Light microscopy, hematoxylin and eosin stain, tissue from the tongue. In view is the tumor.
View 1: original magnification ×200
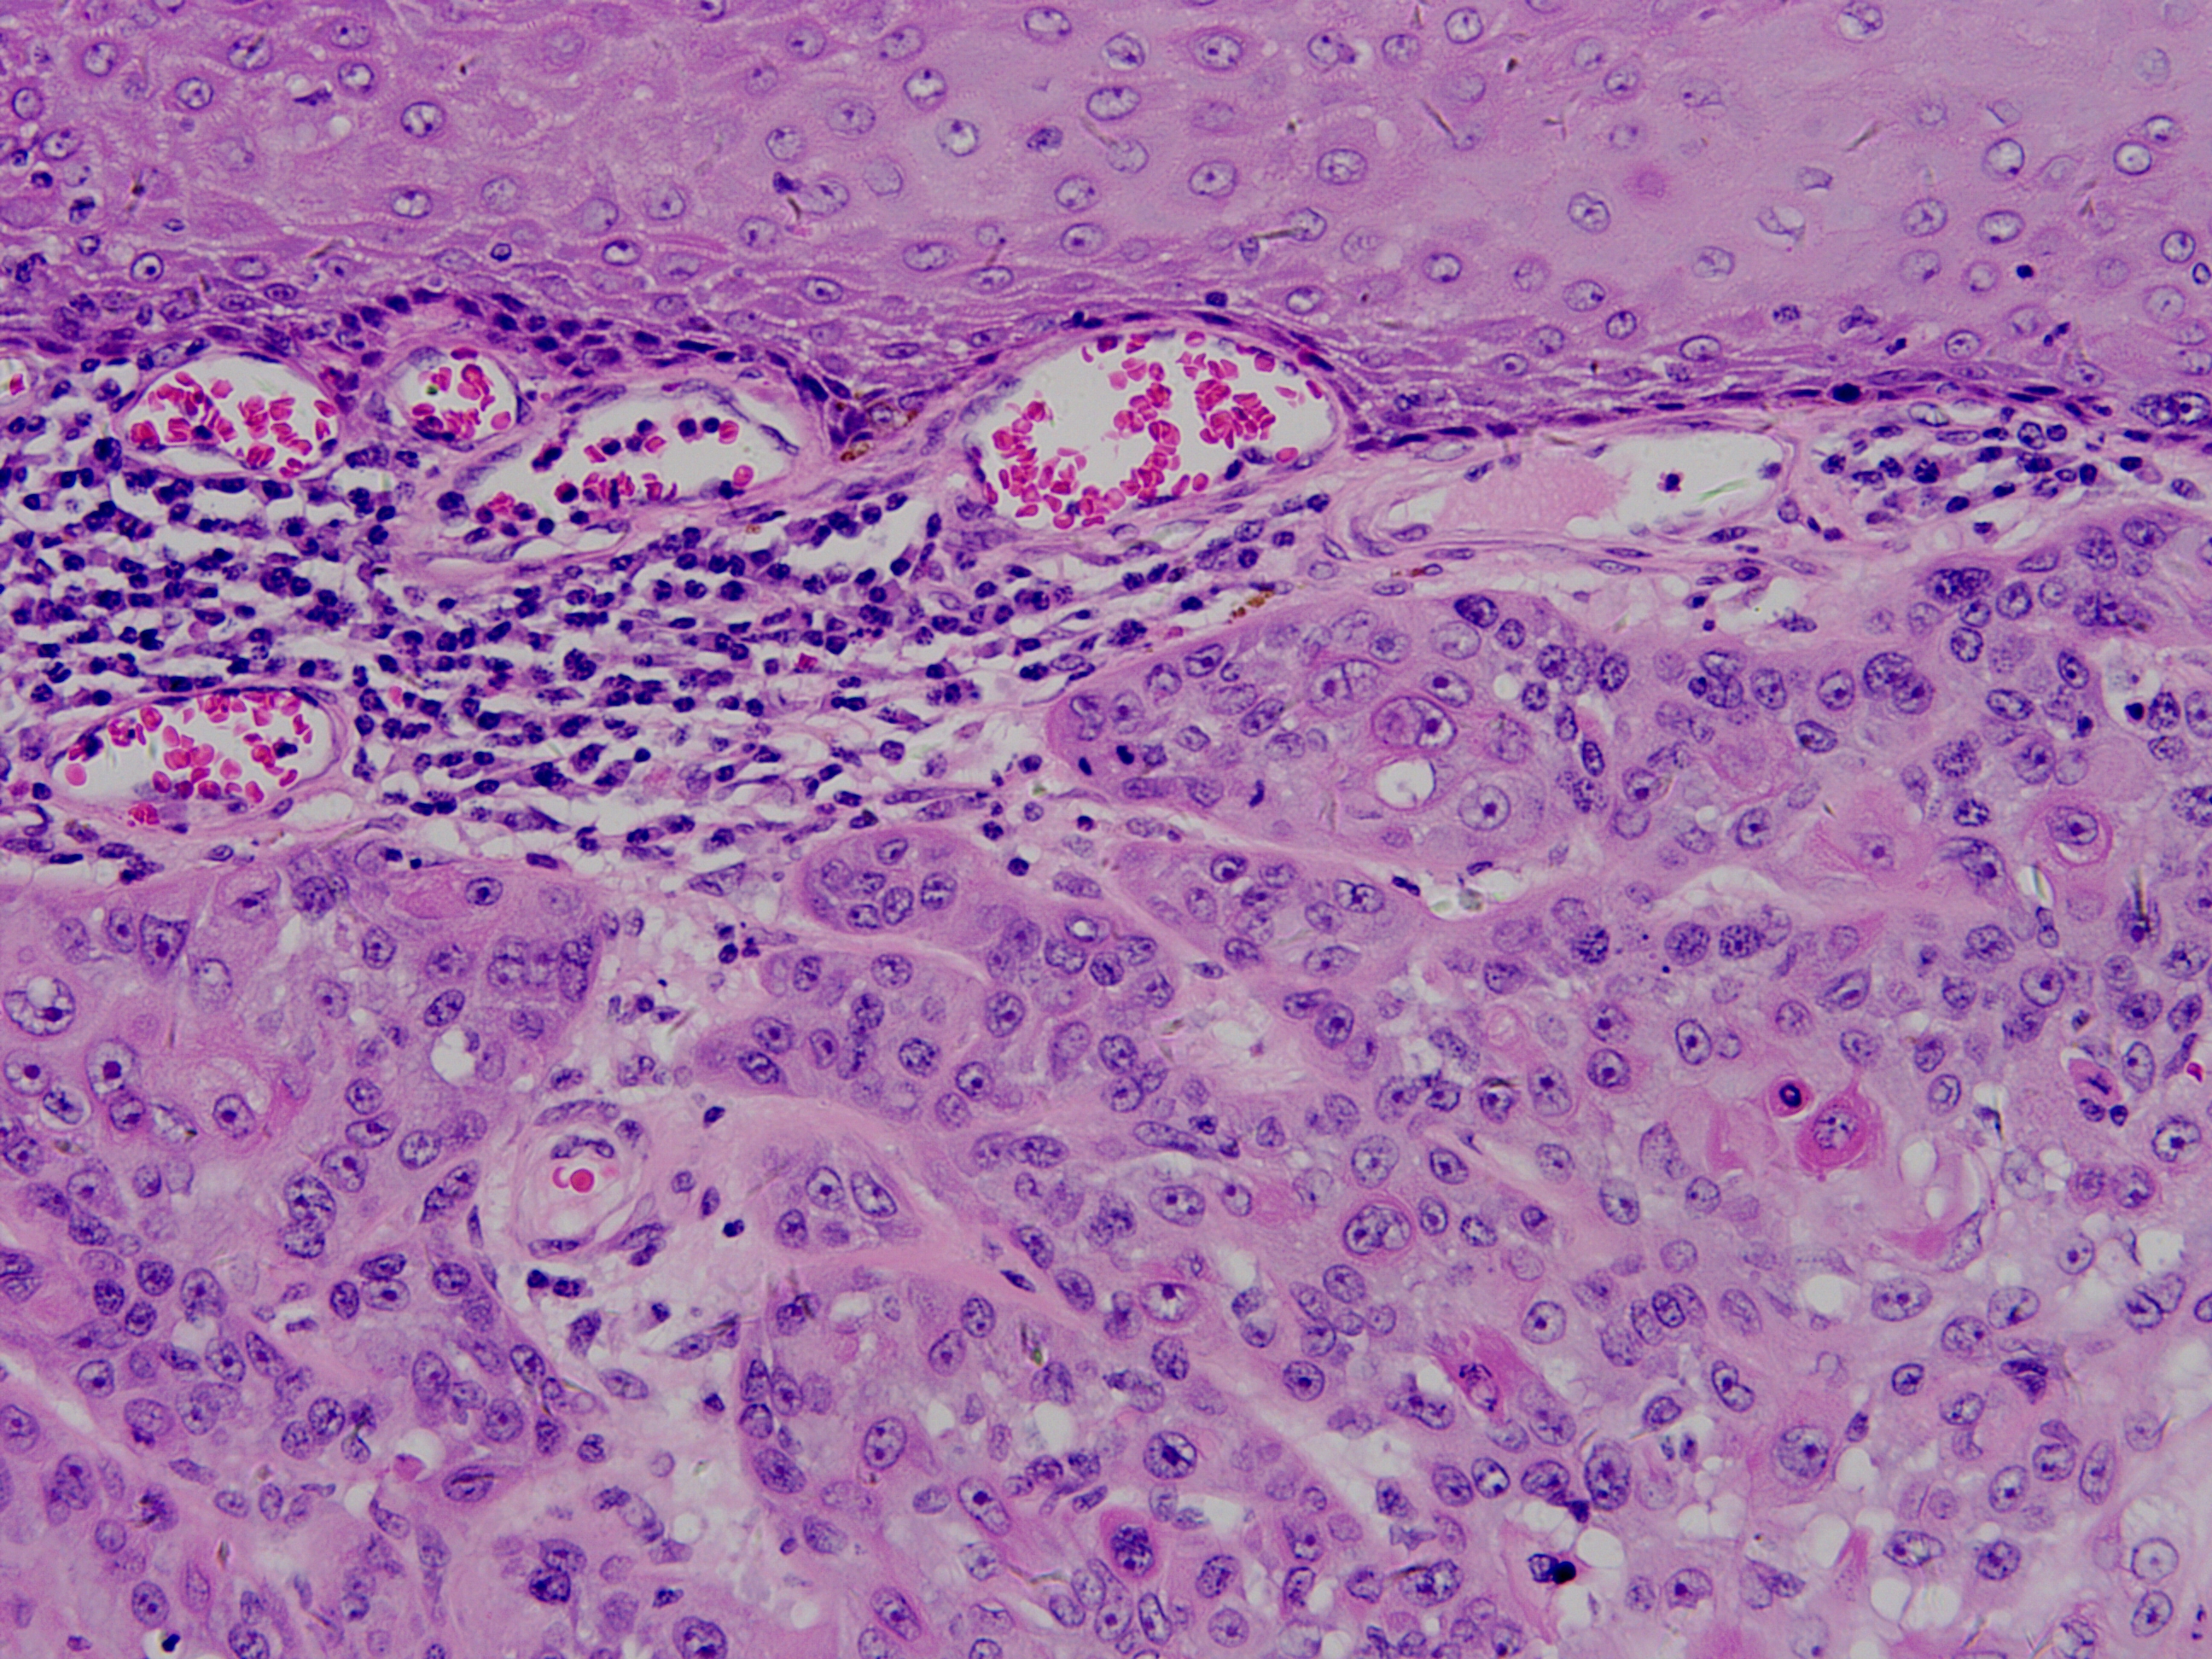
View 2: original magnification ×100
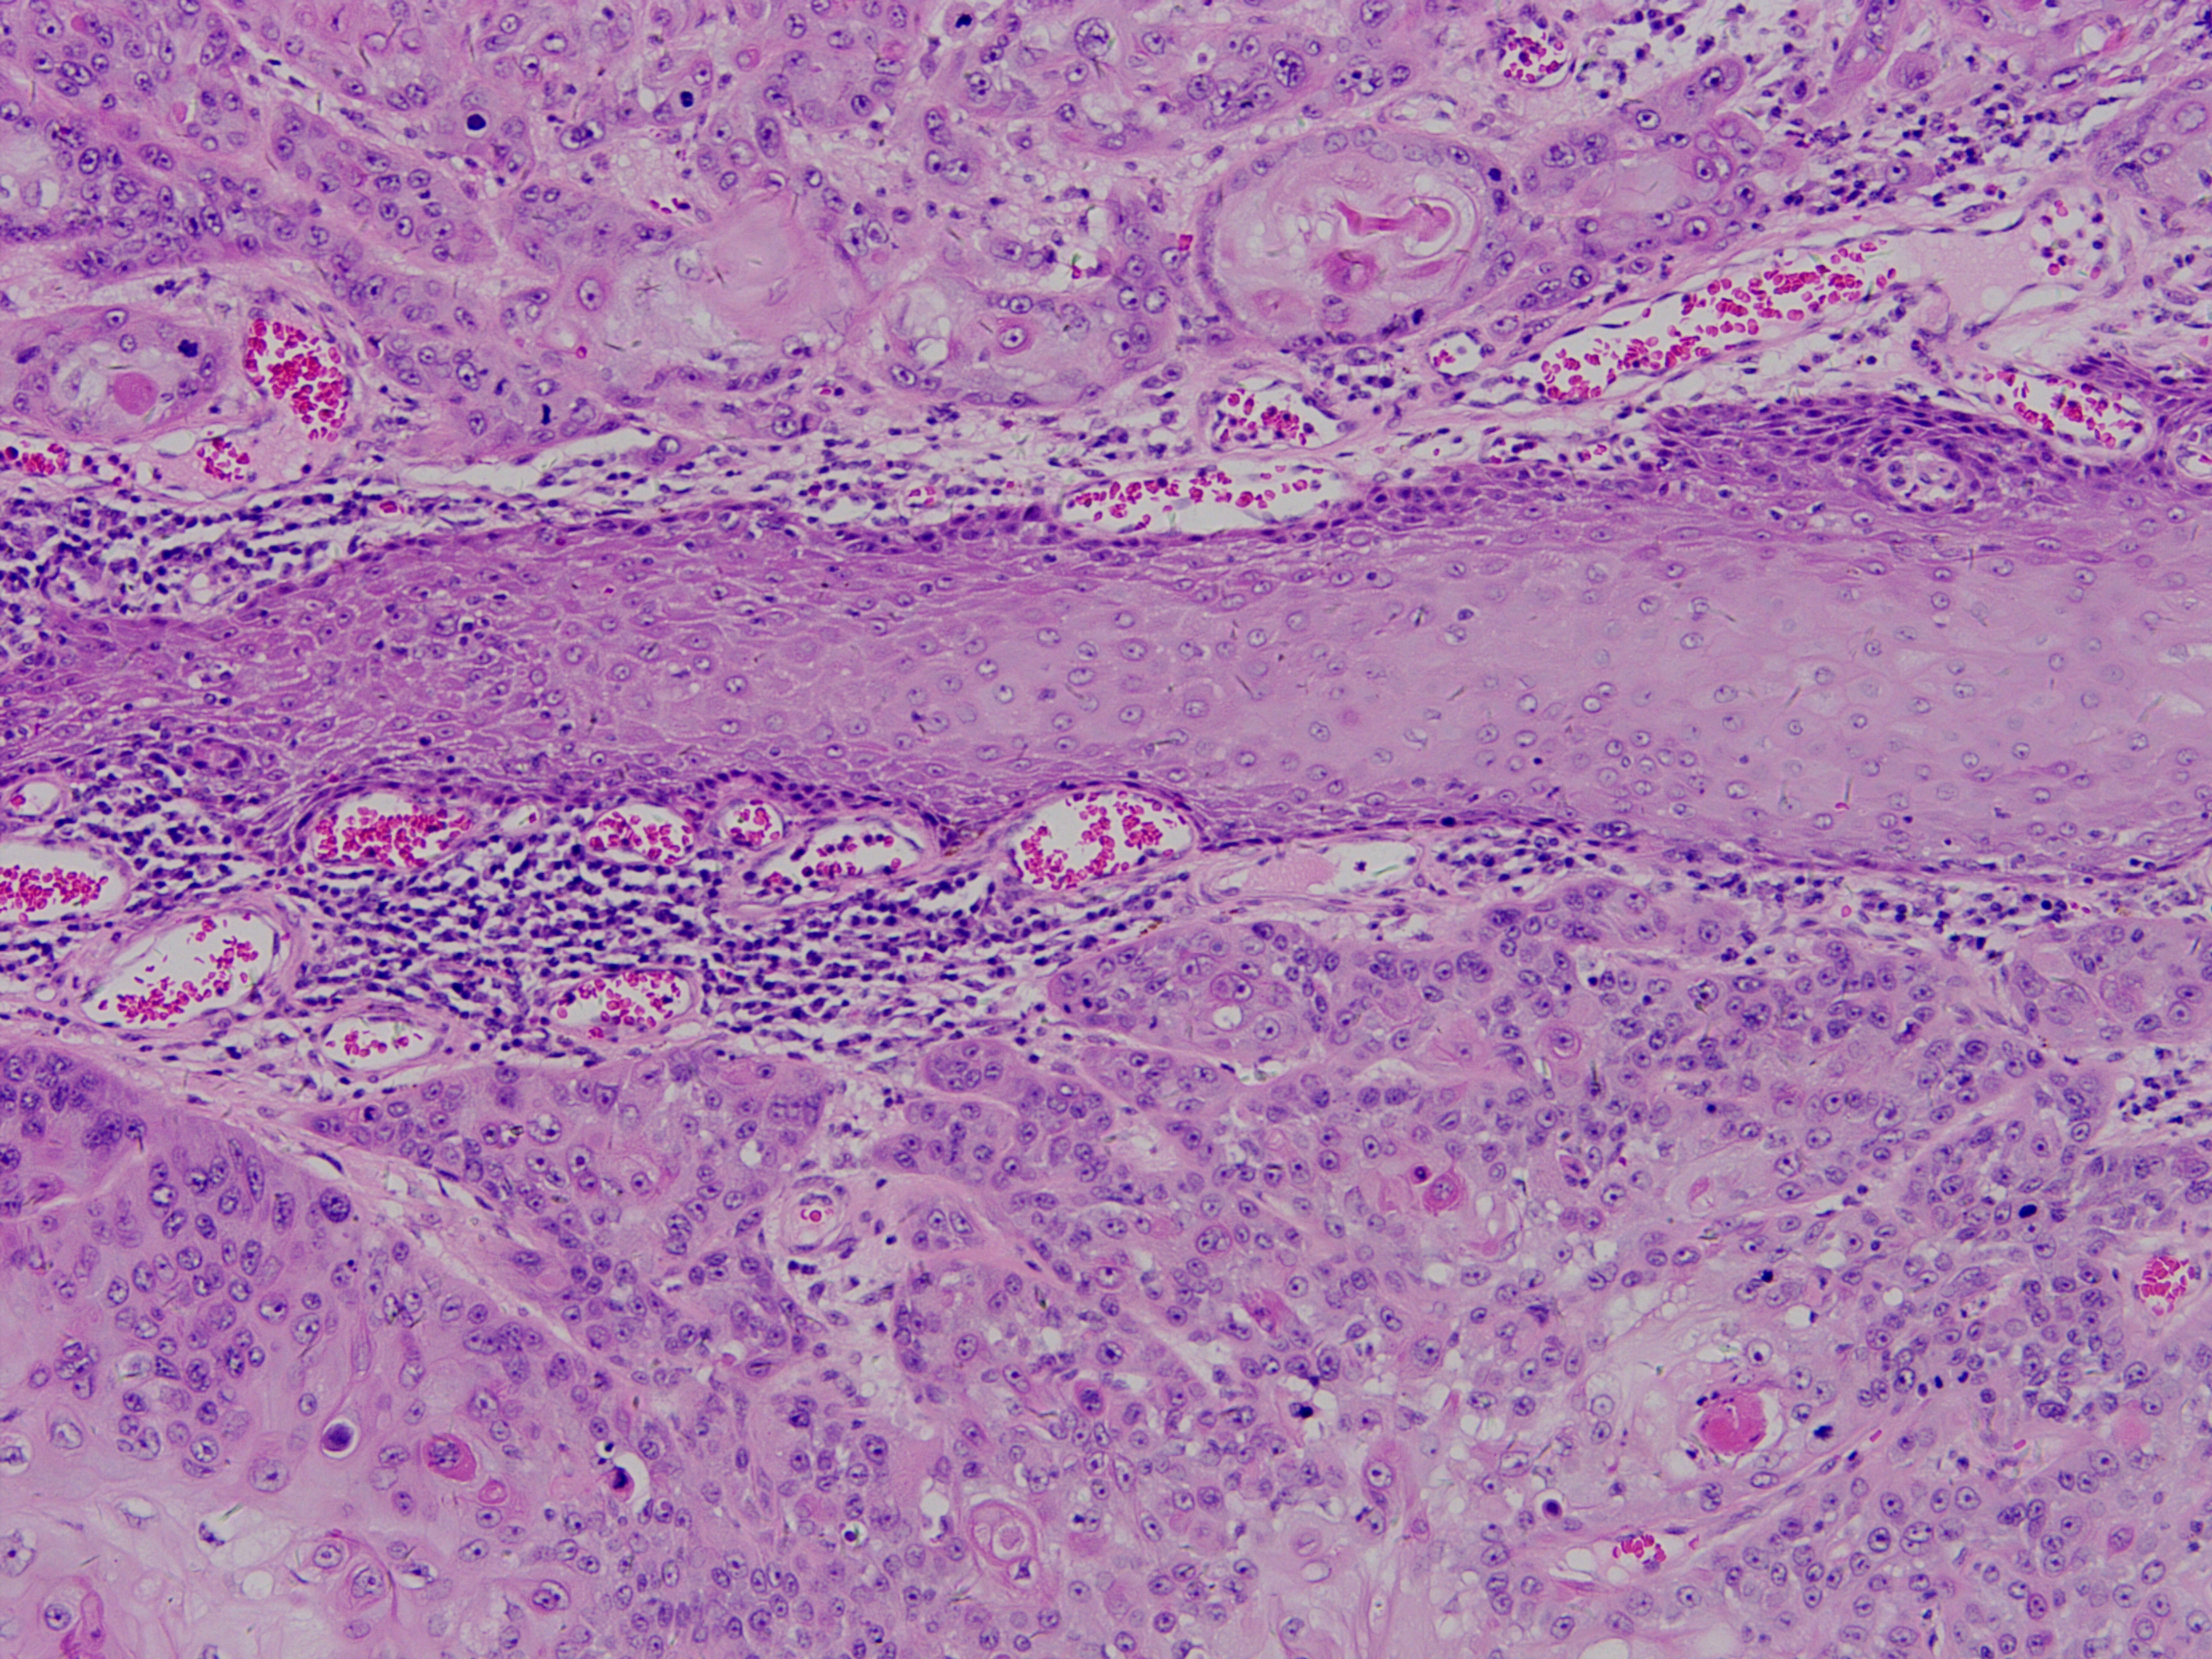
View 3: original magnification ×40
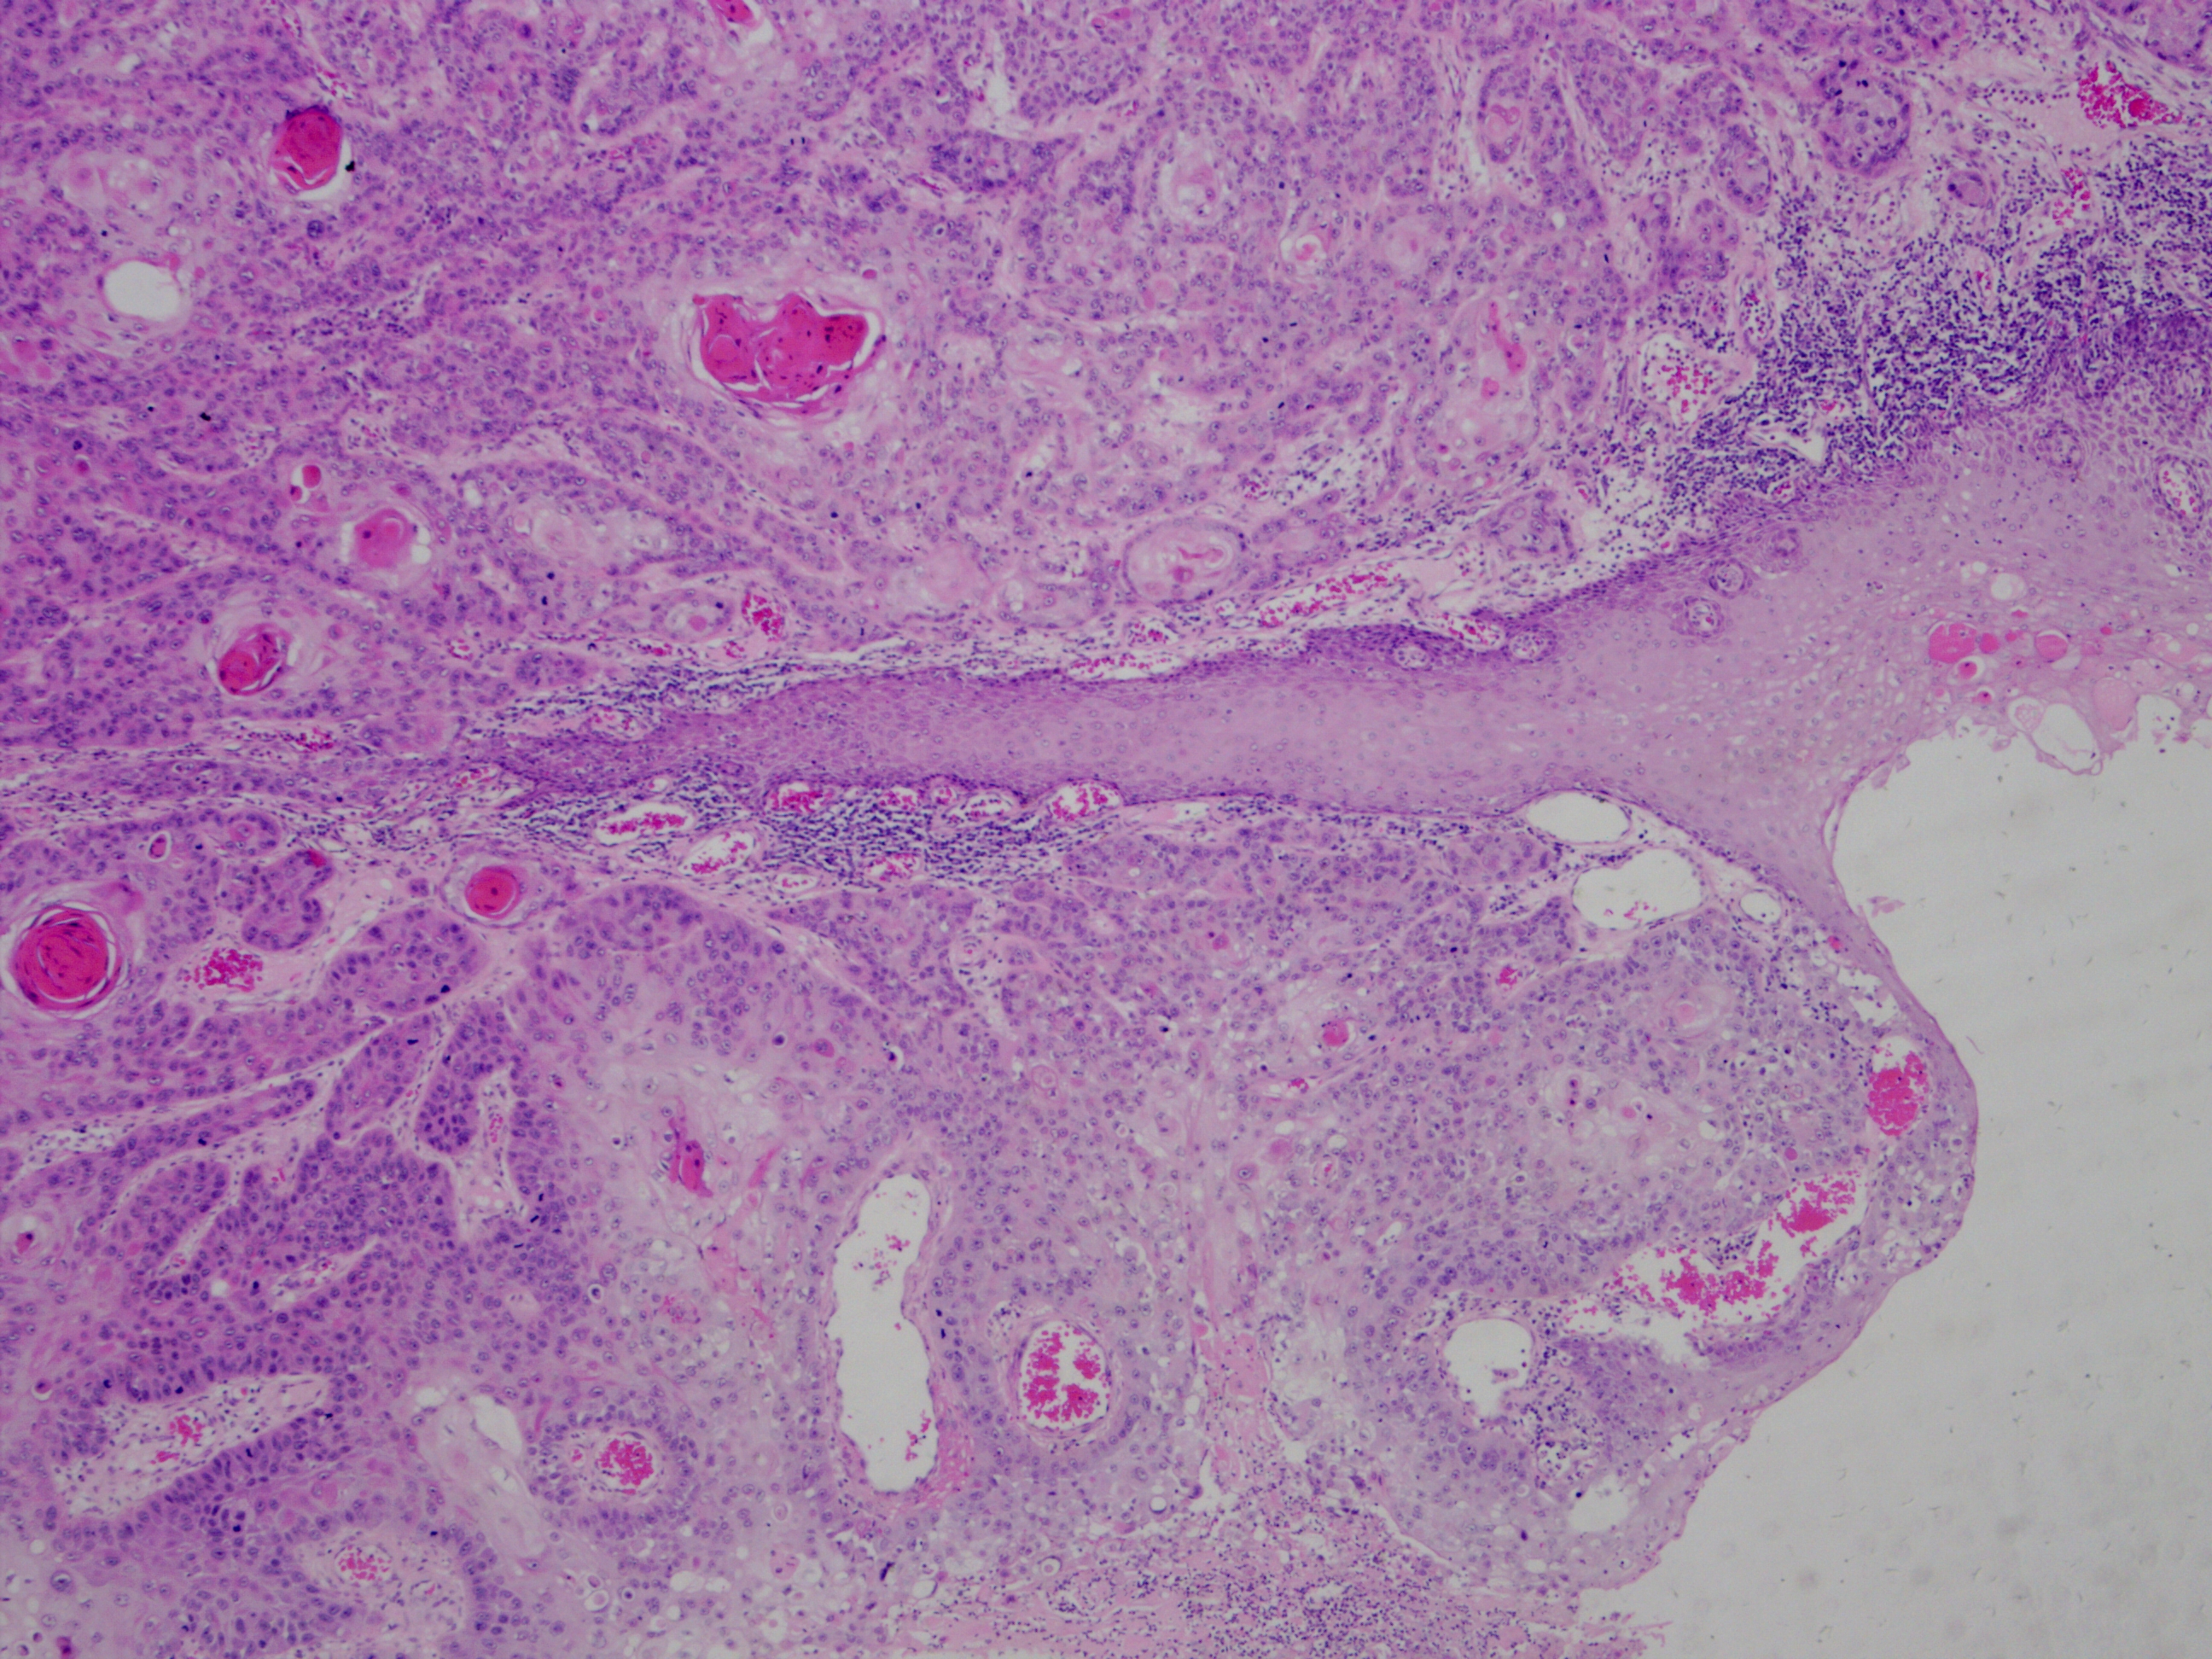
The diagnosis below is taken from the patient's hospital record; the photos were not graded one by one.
{
  "diagnosis": "squamous cell carcinoma",
  "differentiation": "well differentiated"
}